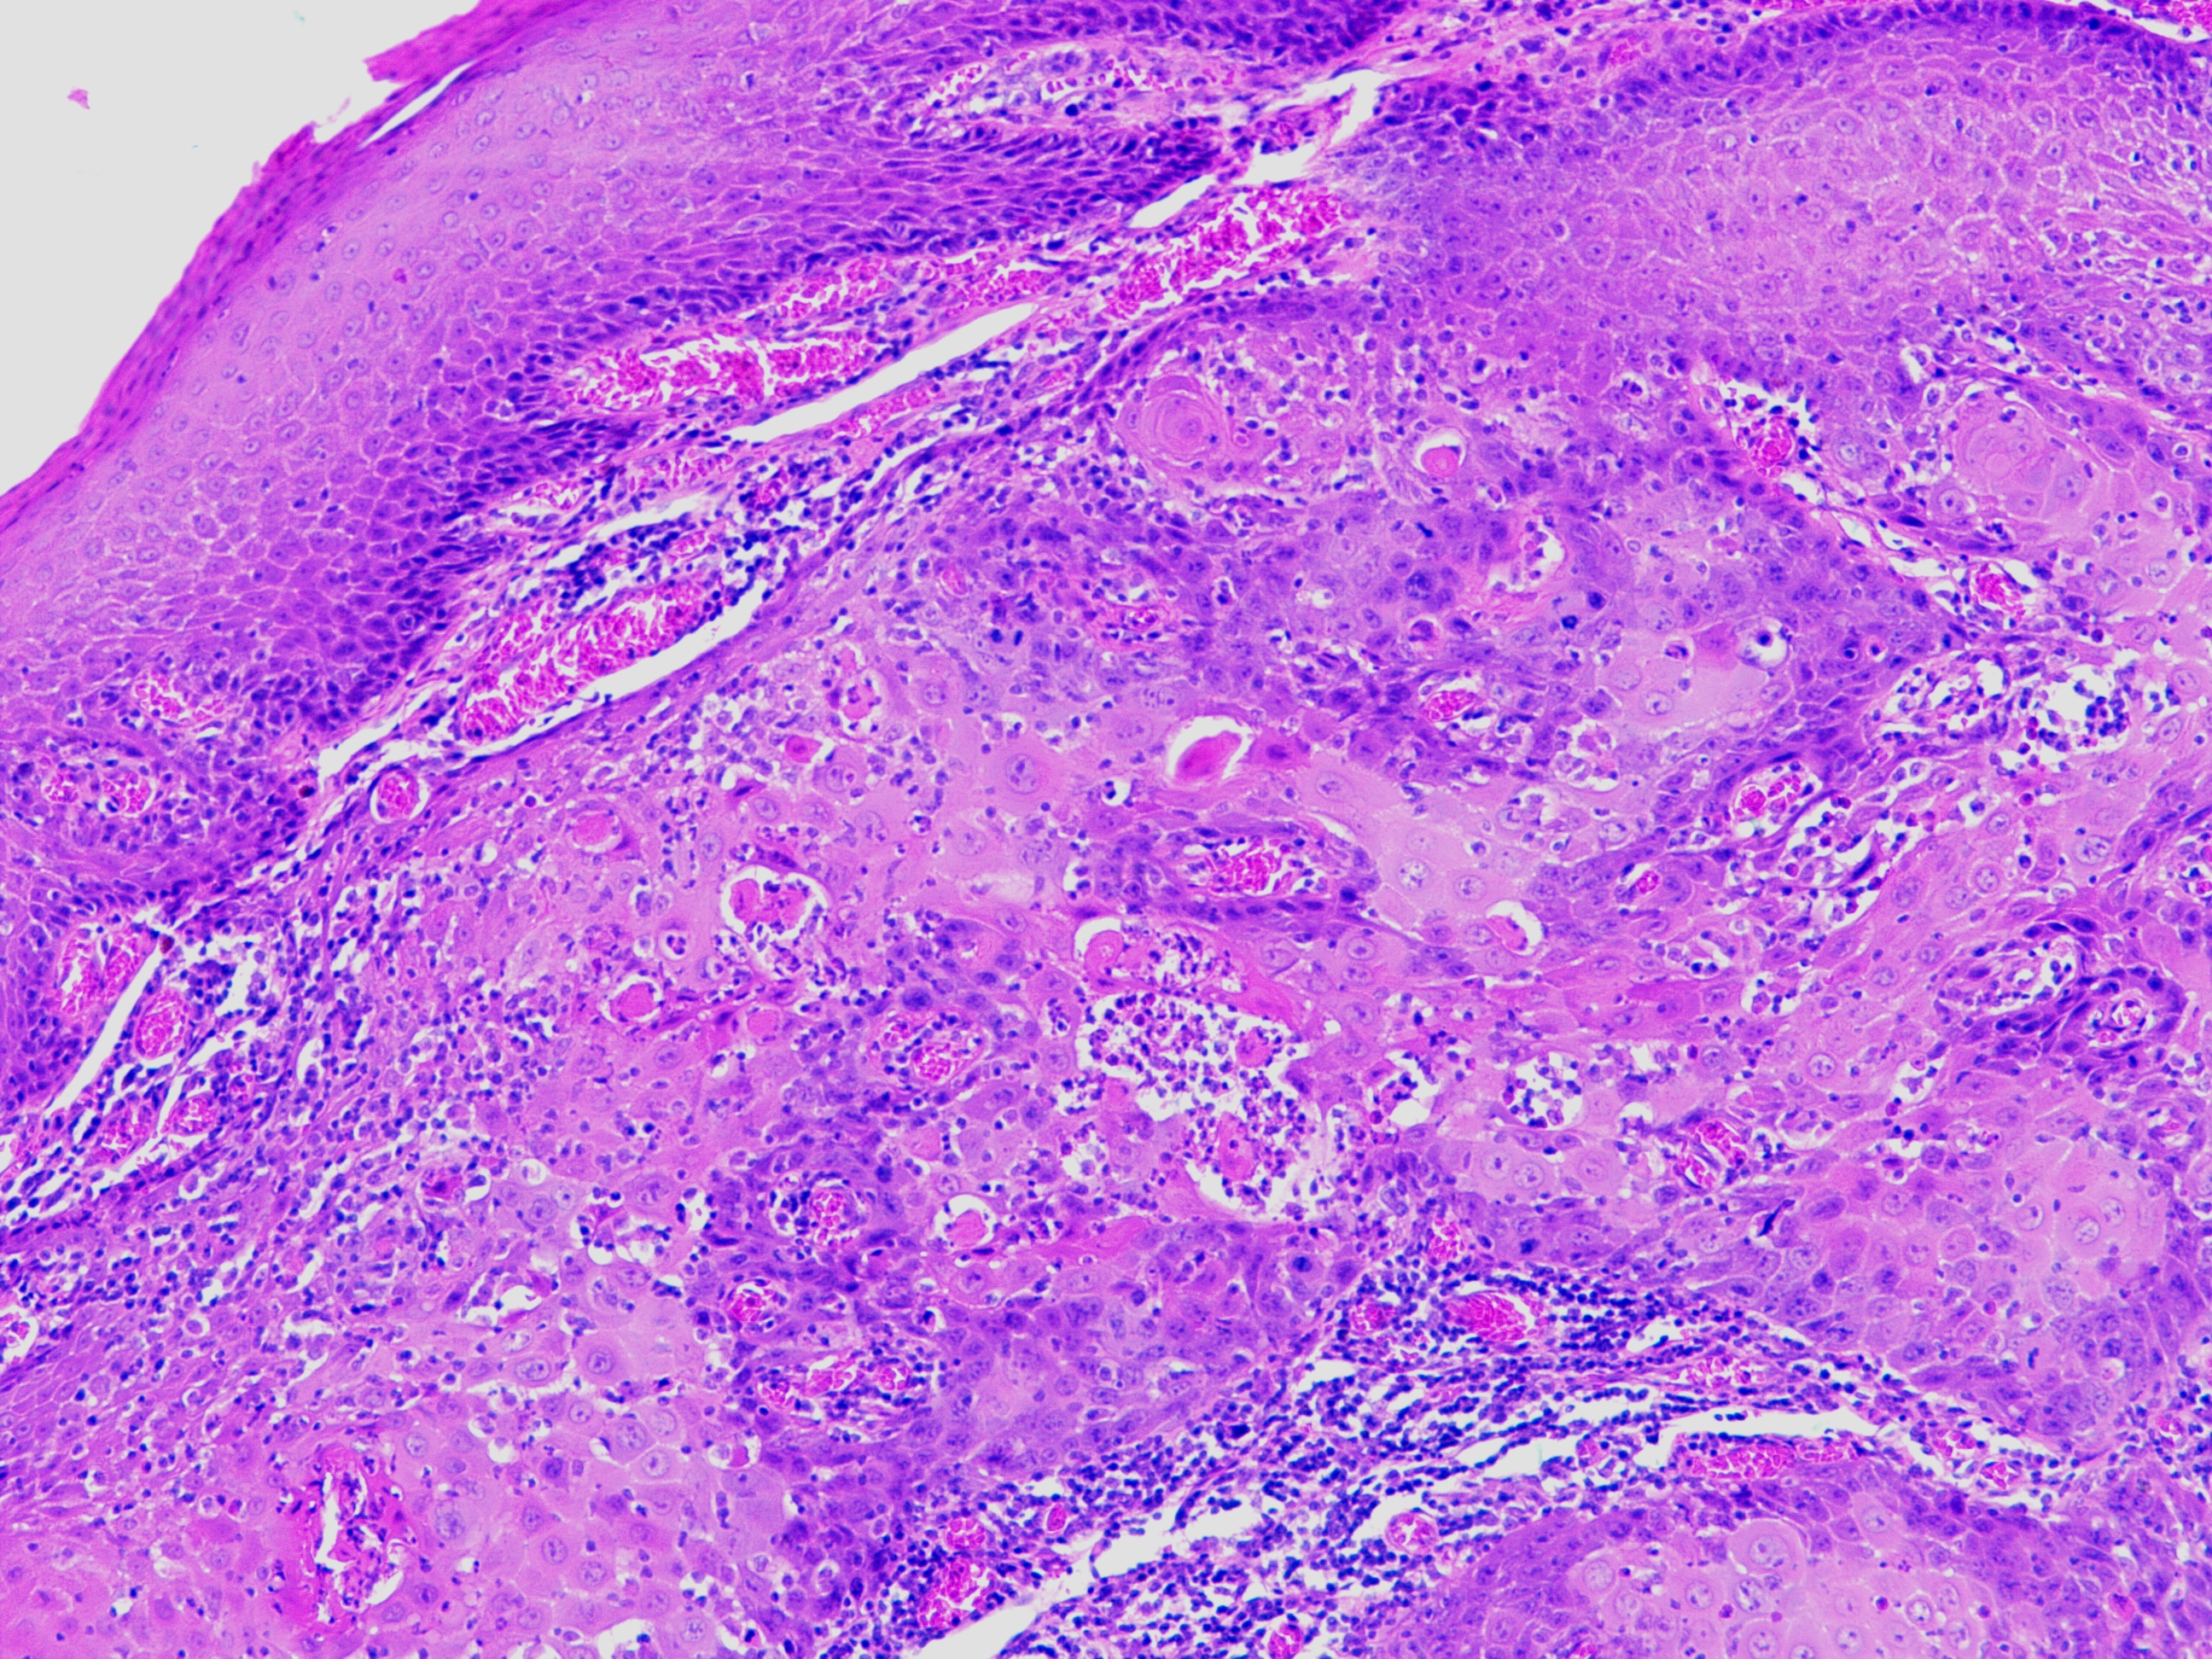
Above: original magnification x100.
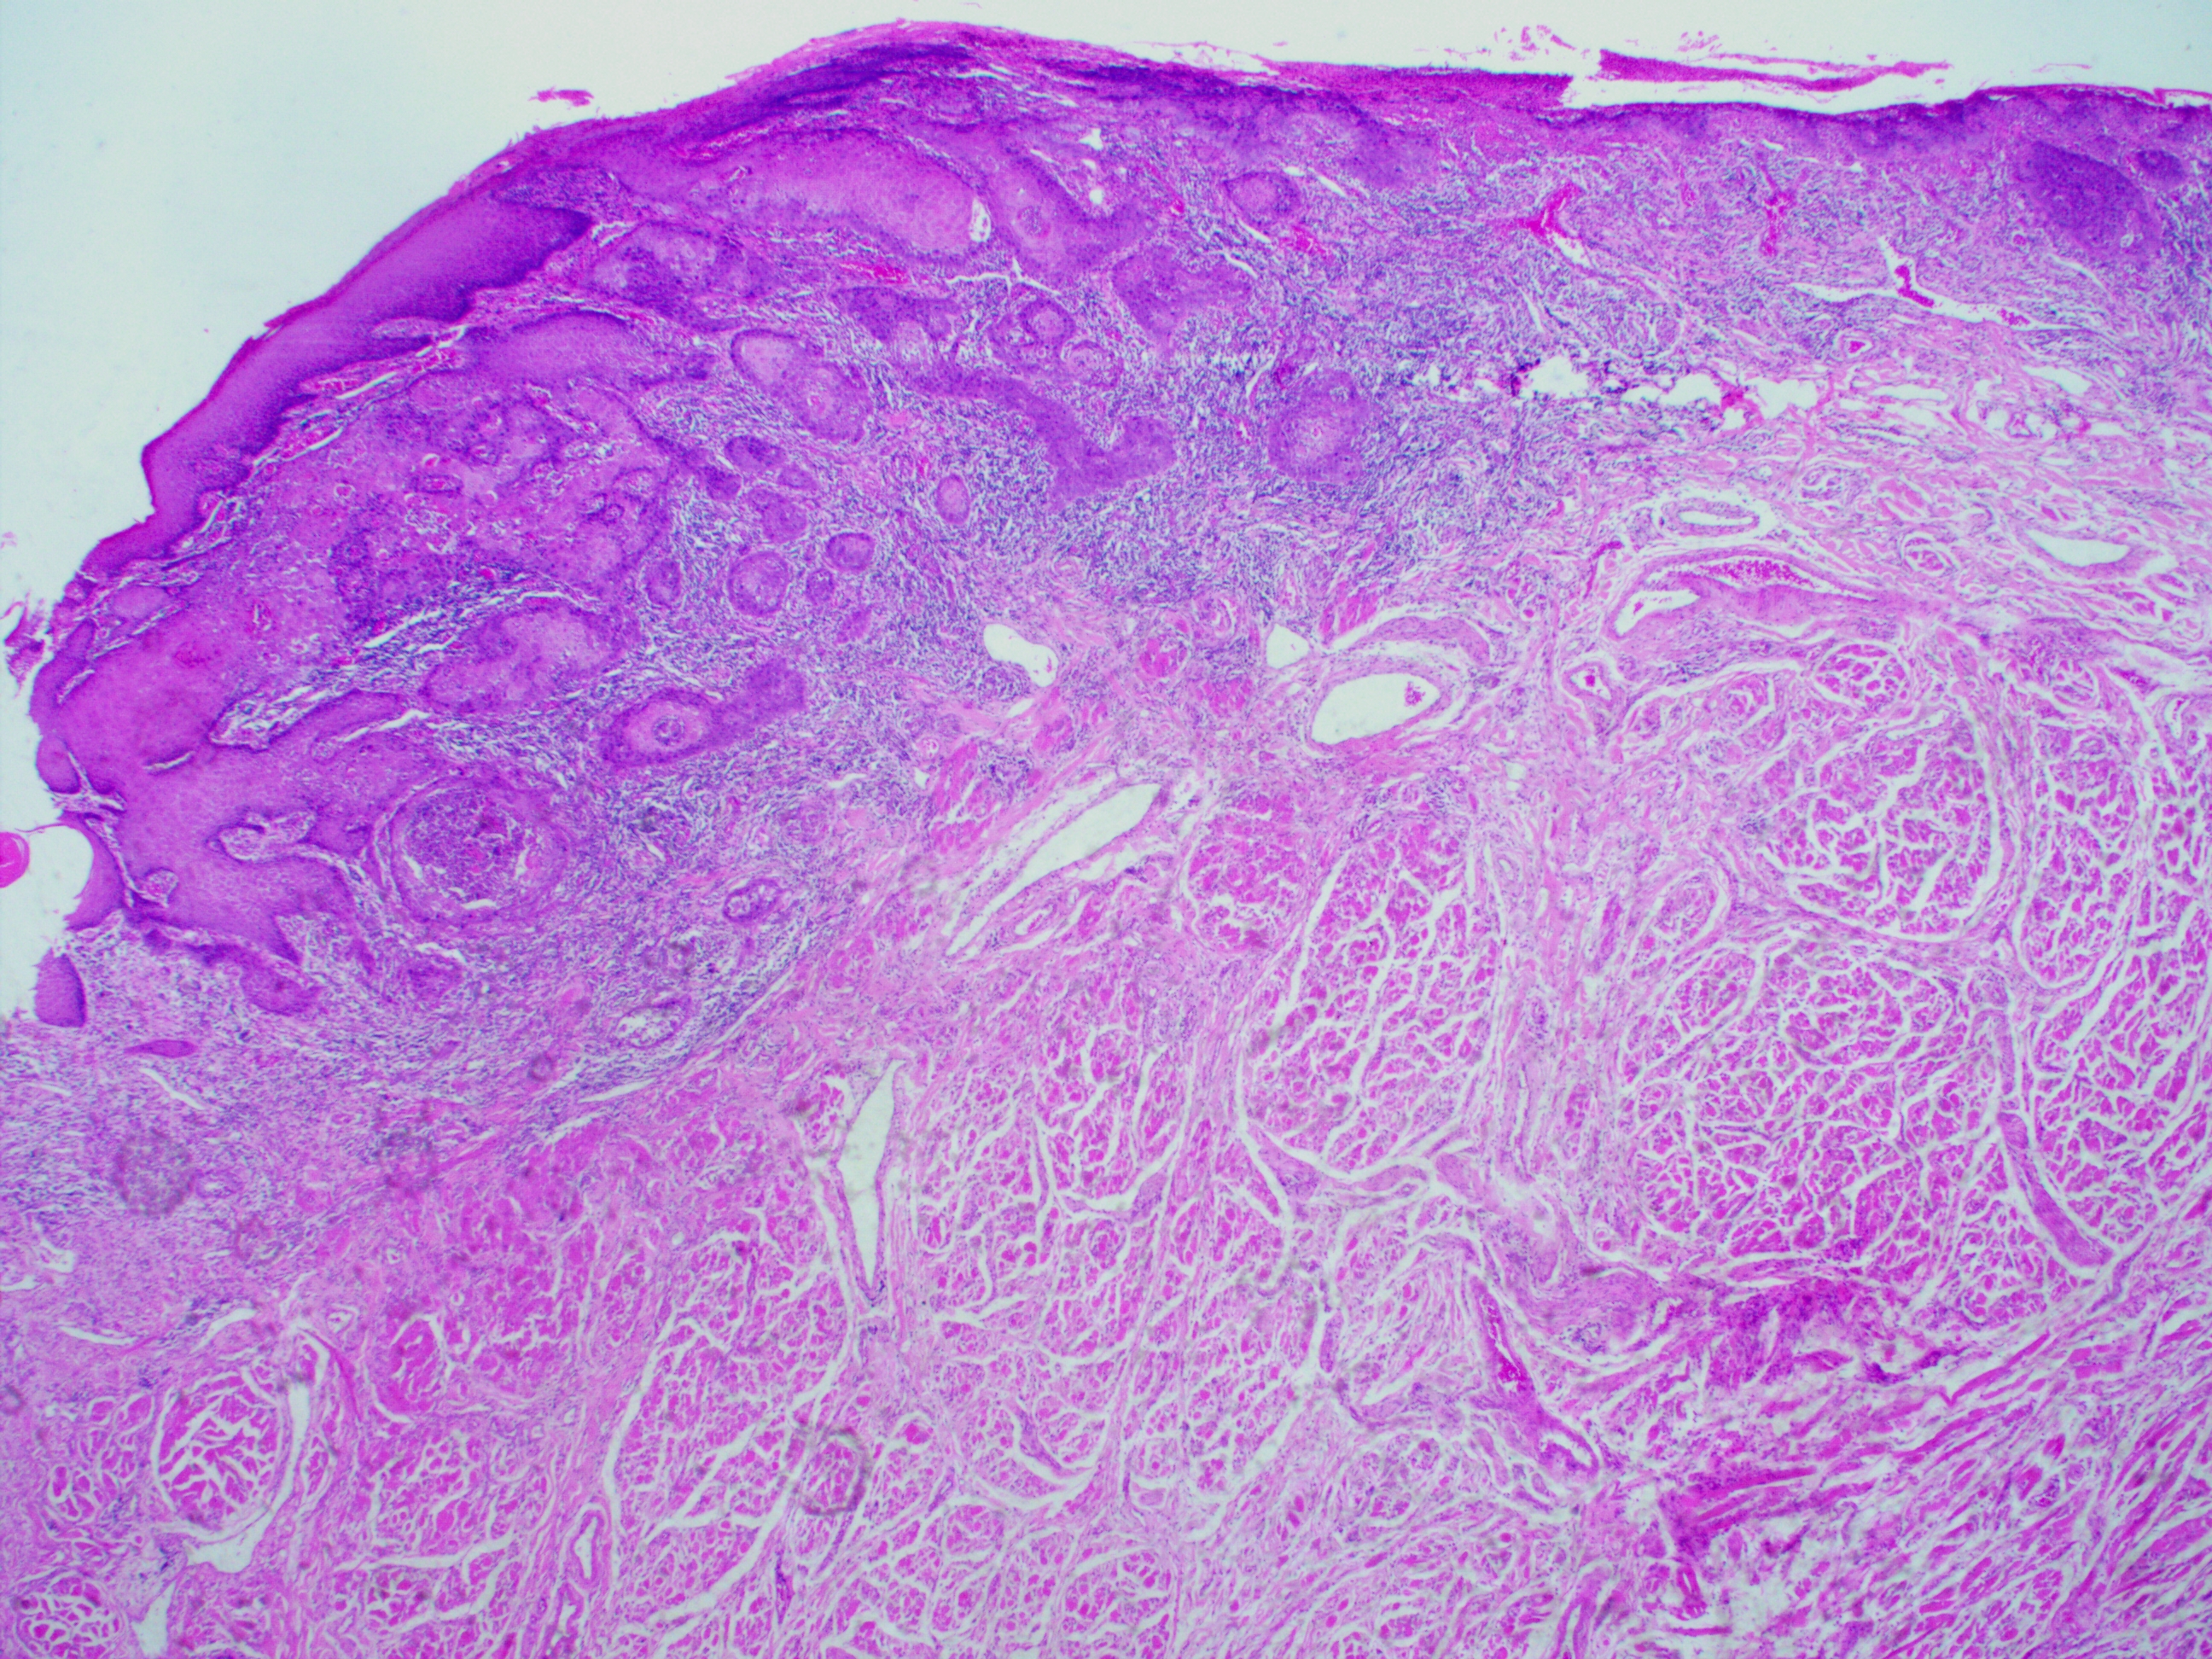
Above: original magnification x20.
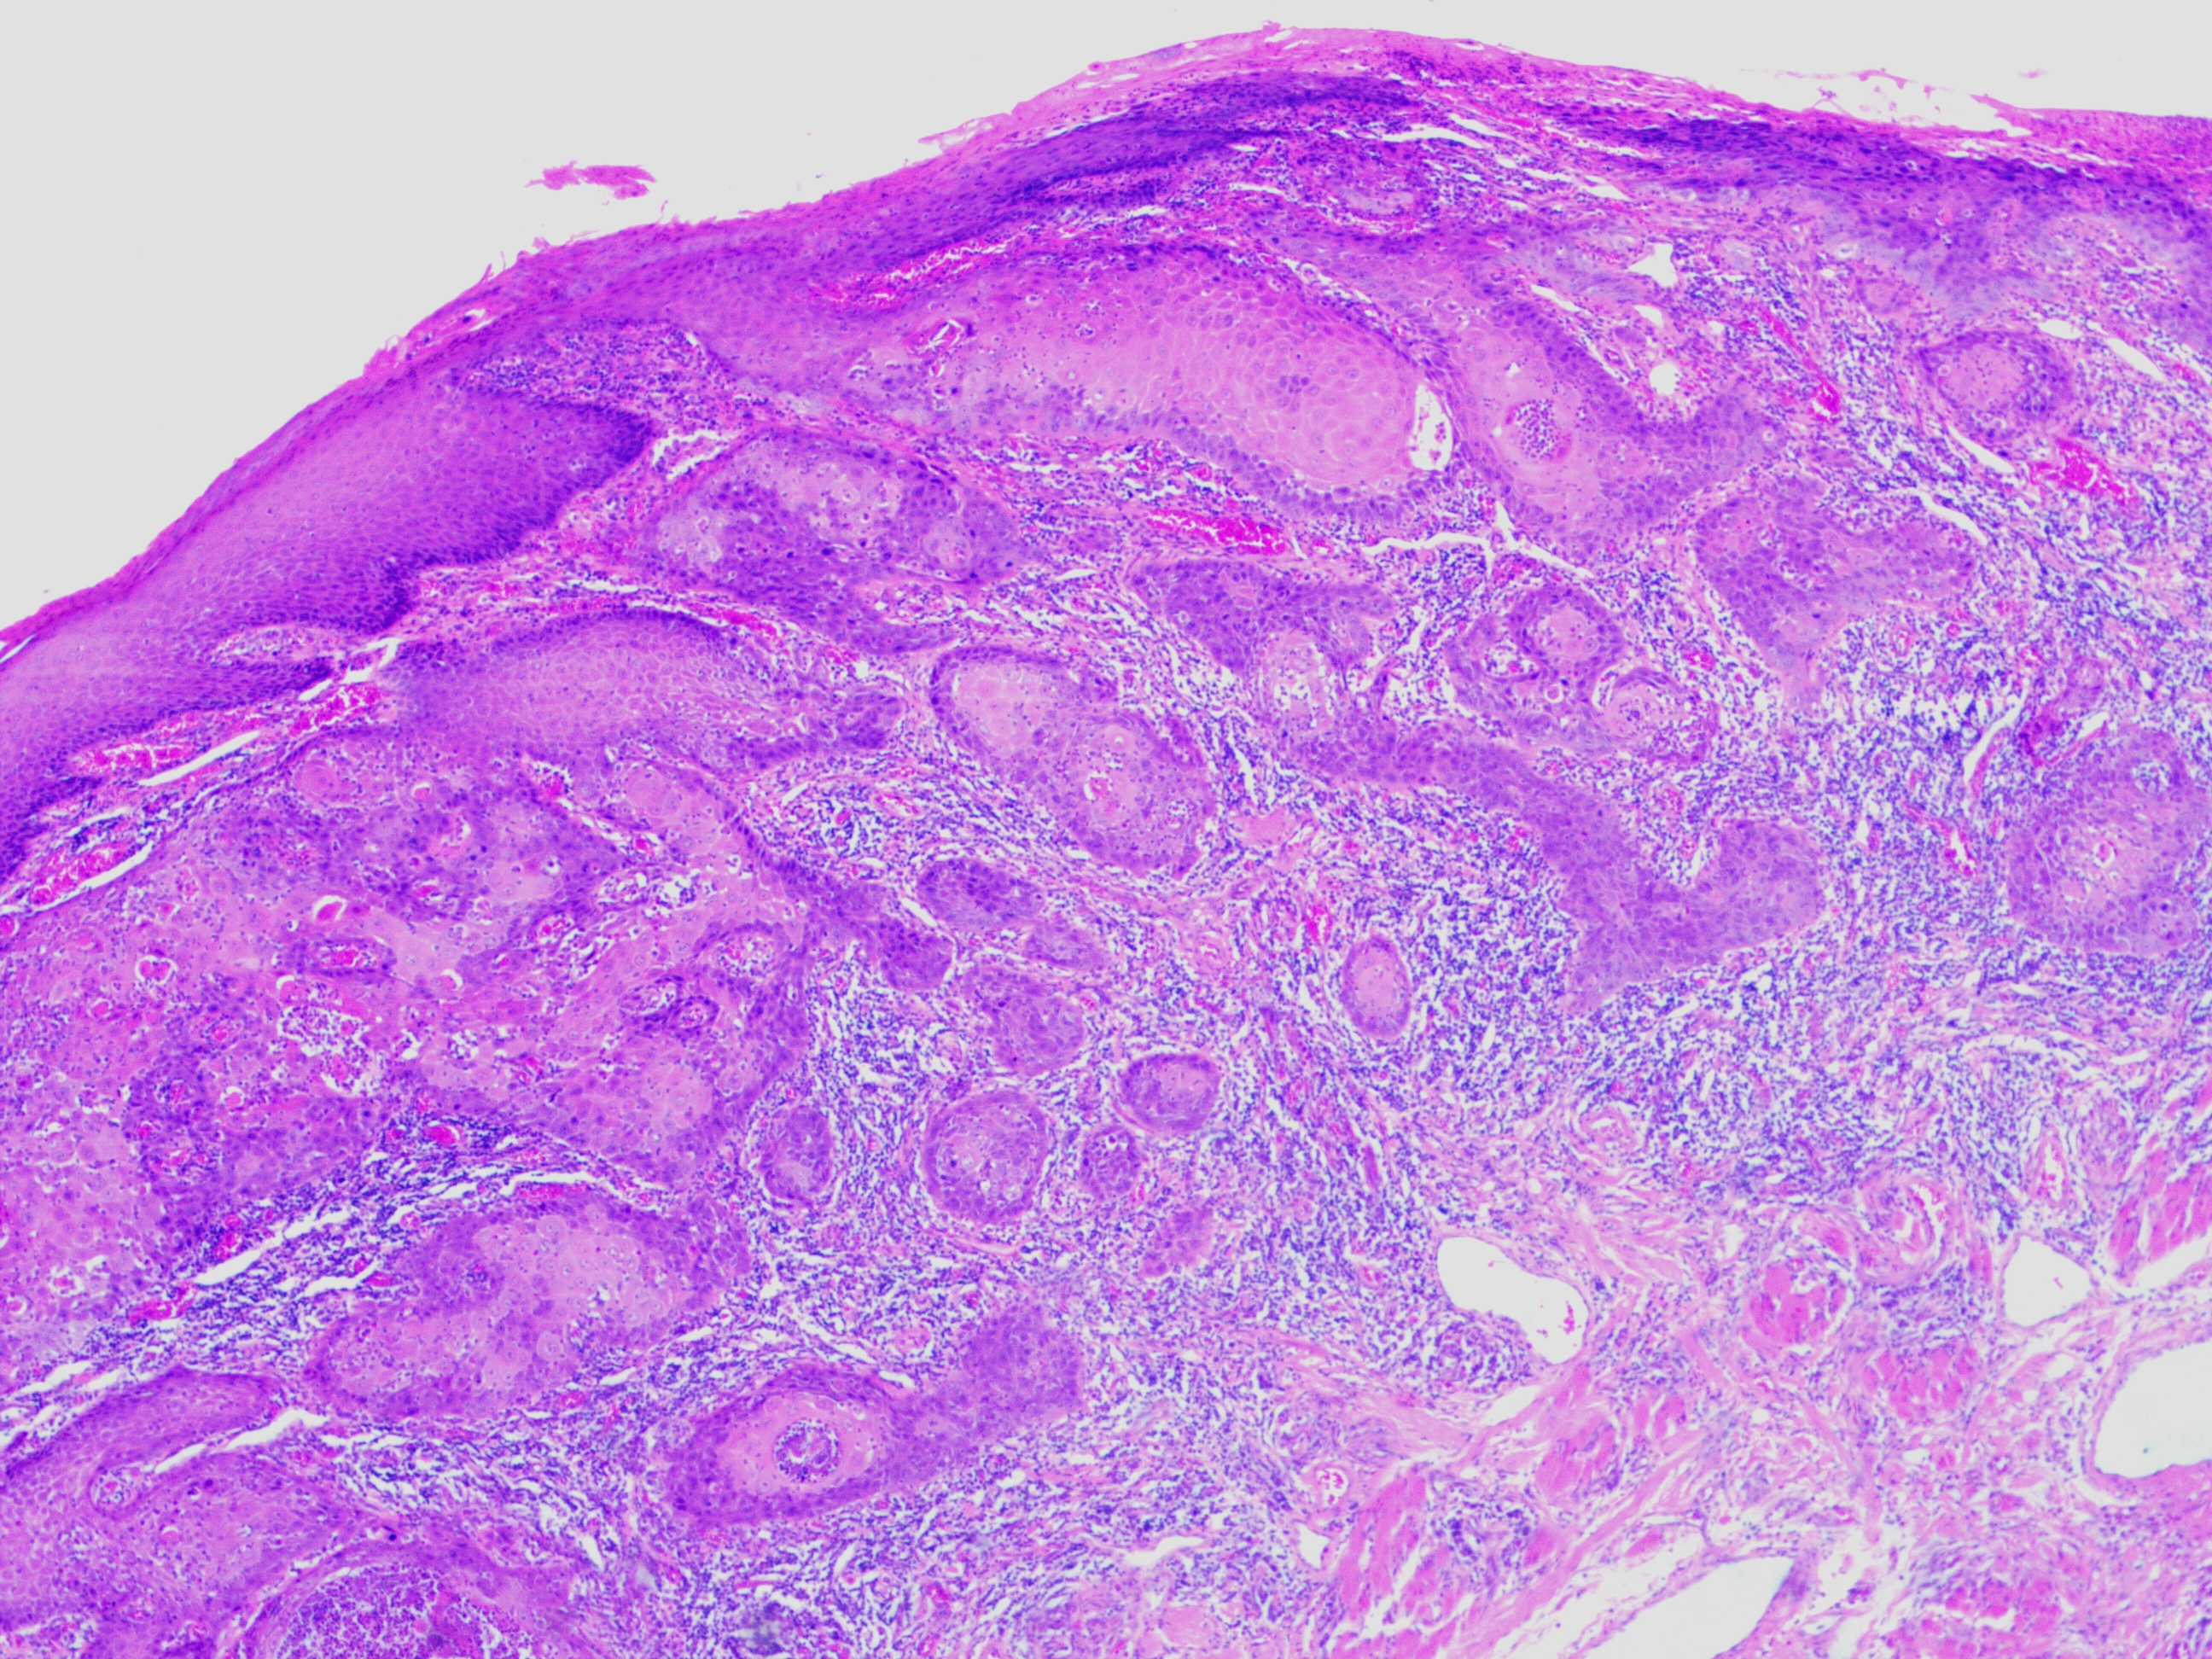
Above: original magnification x40.
Three views of one area: a lesion removed from the inner cheek, stained with H&E, showing the tumor.
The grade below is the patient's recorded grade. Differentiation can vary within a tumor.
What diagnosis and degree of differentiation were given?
Moderately differentiated squamous cell carcinoma (G2).